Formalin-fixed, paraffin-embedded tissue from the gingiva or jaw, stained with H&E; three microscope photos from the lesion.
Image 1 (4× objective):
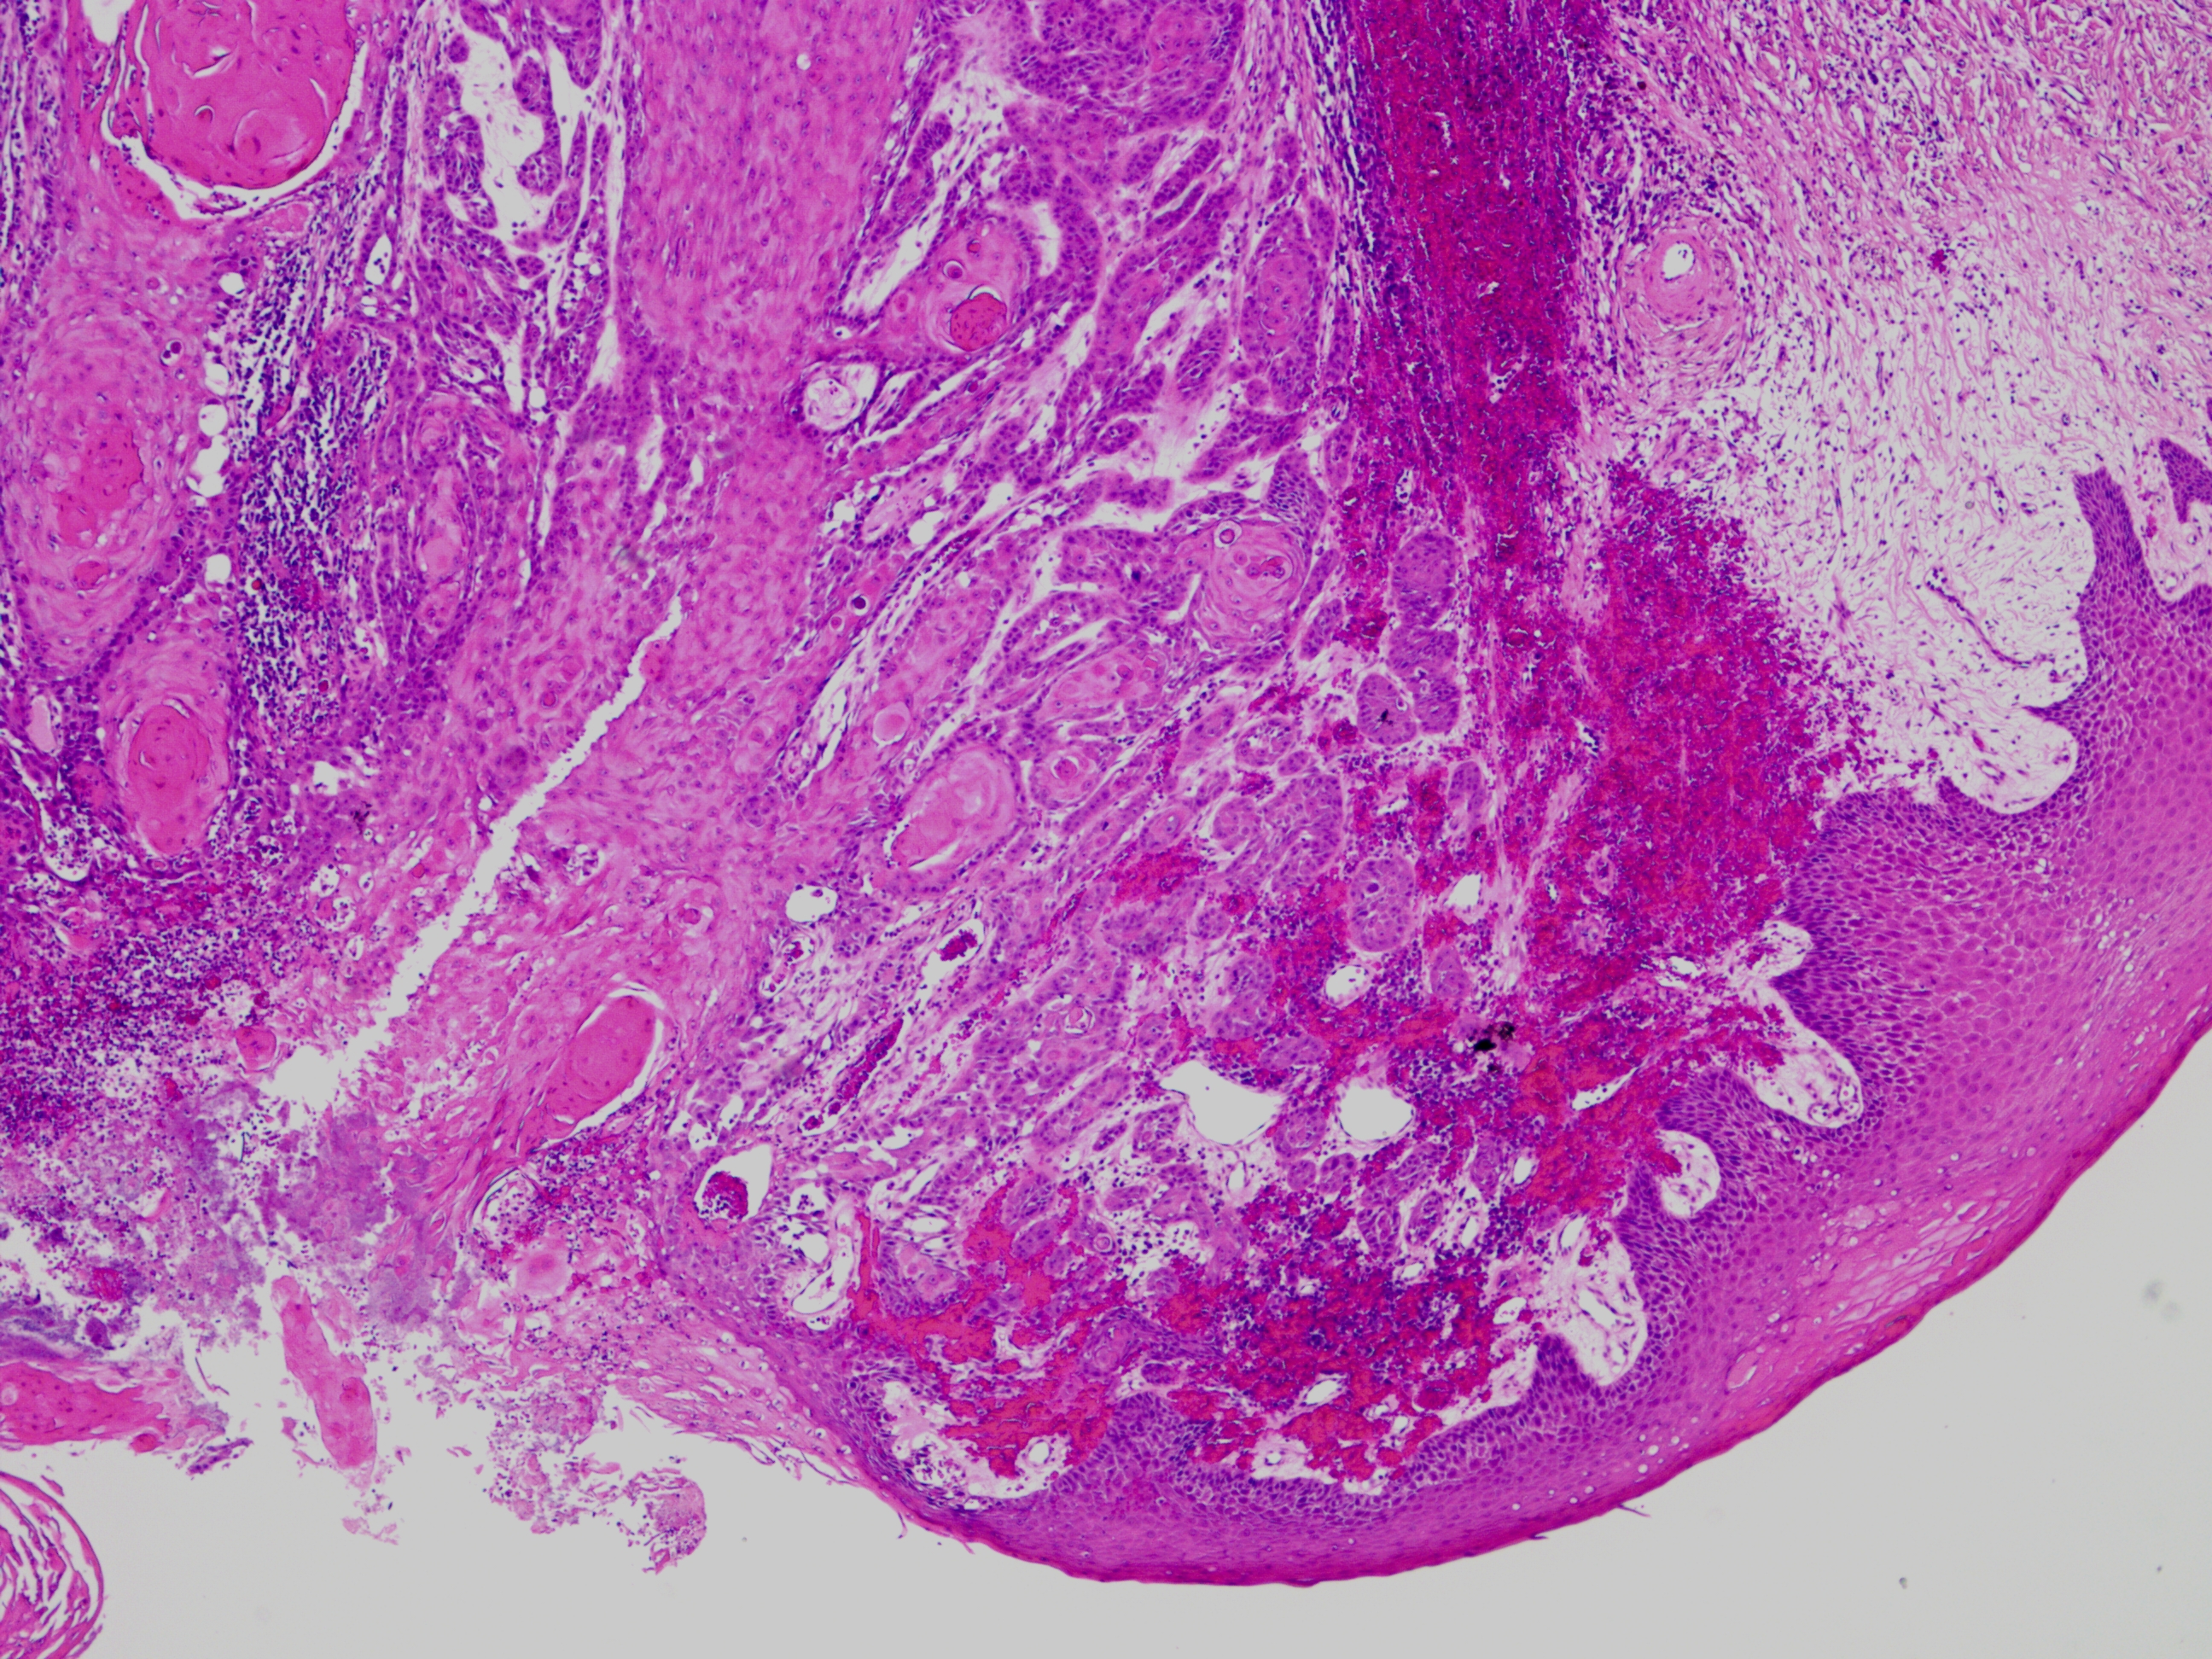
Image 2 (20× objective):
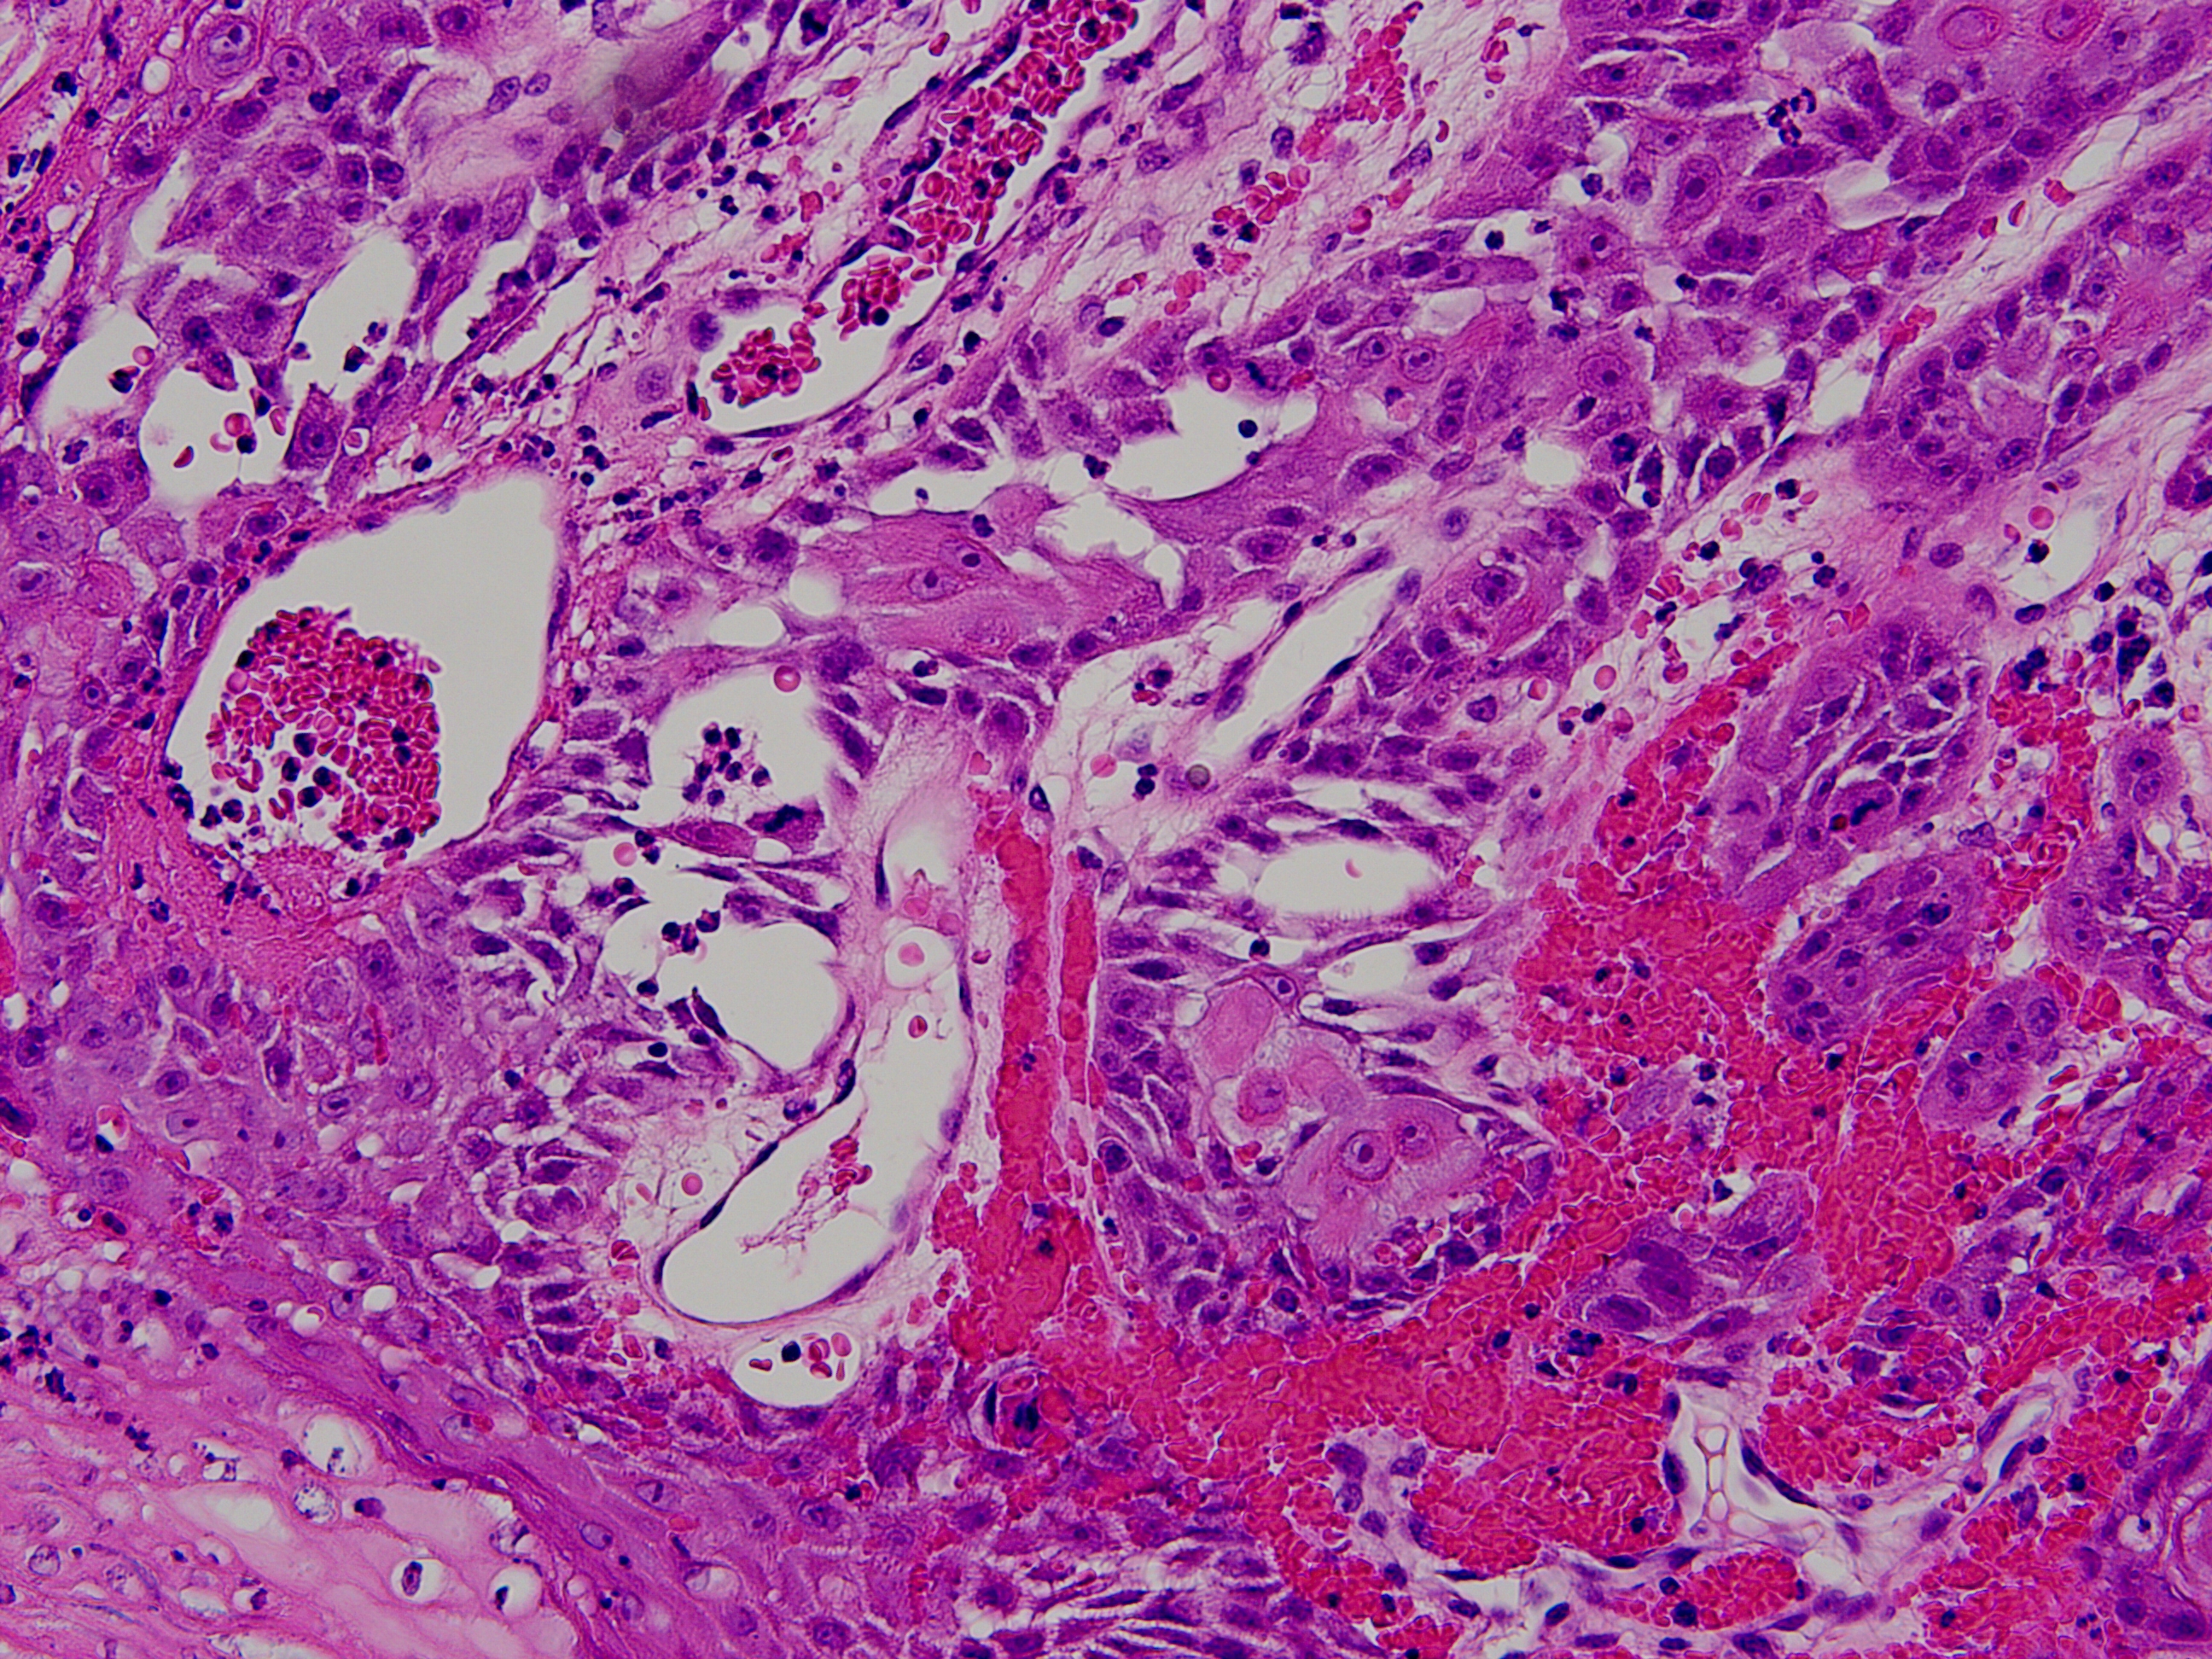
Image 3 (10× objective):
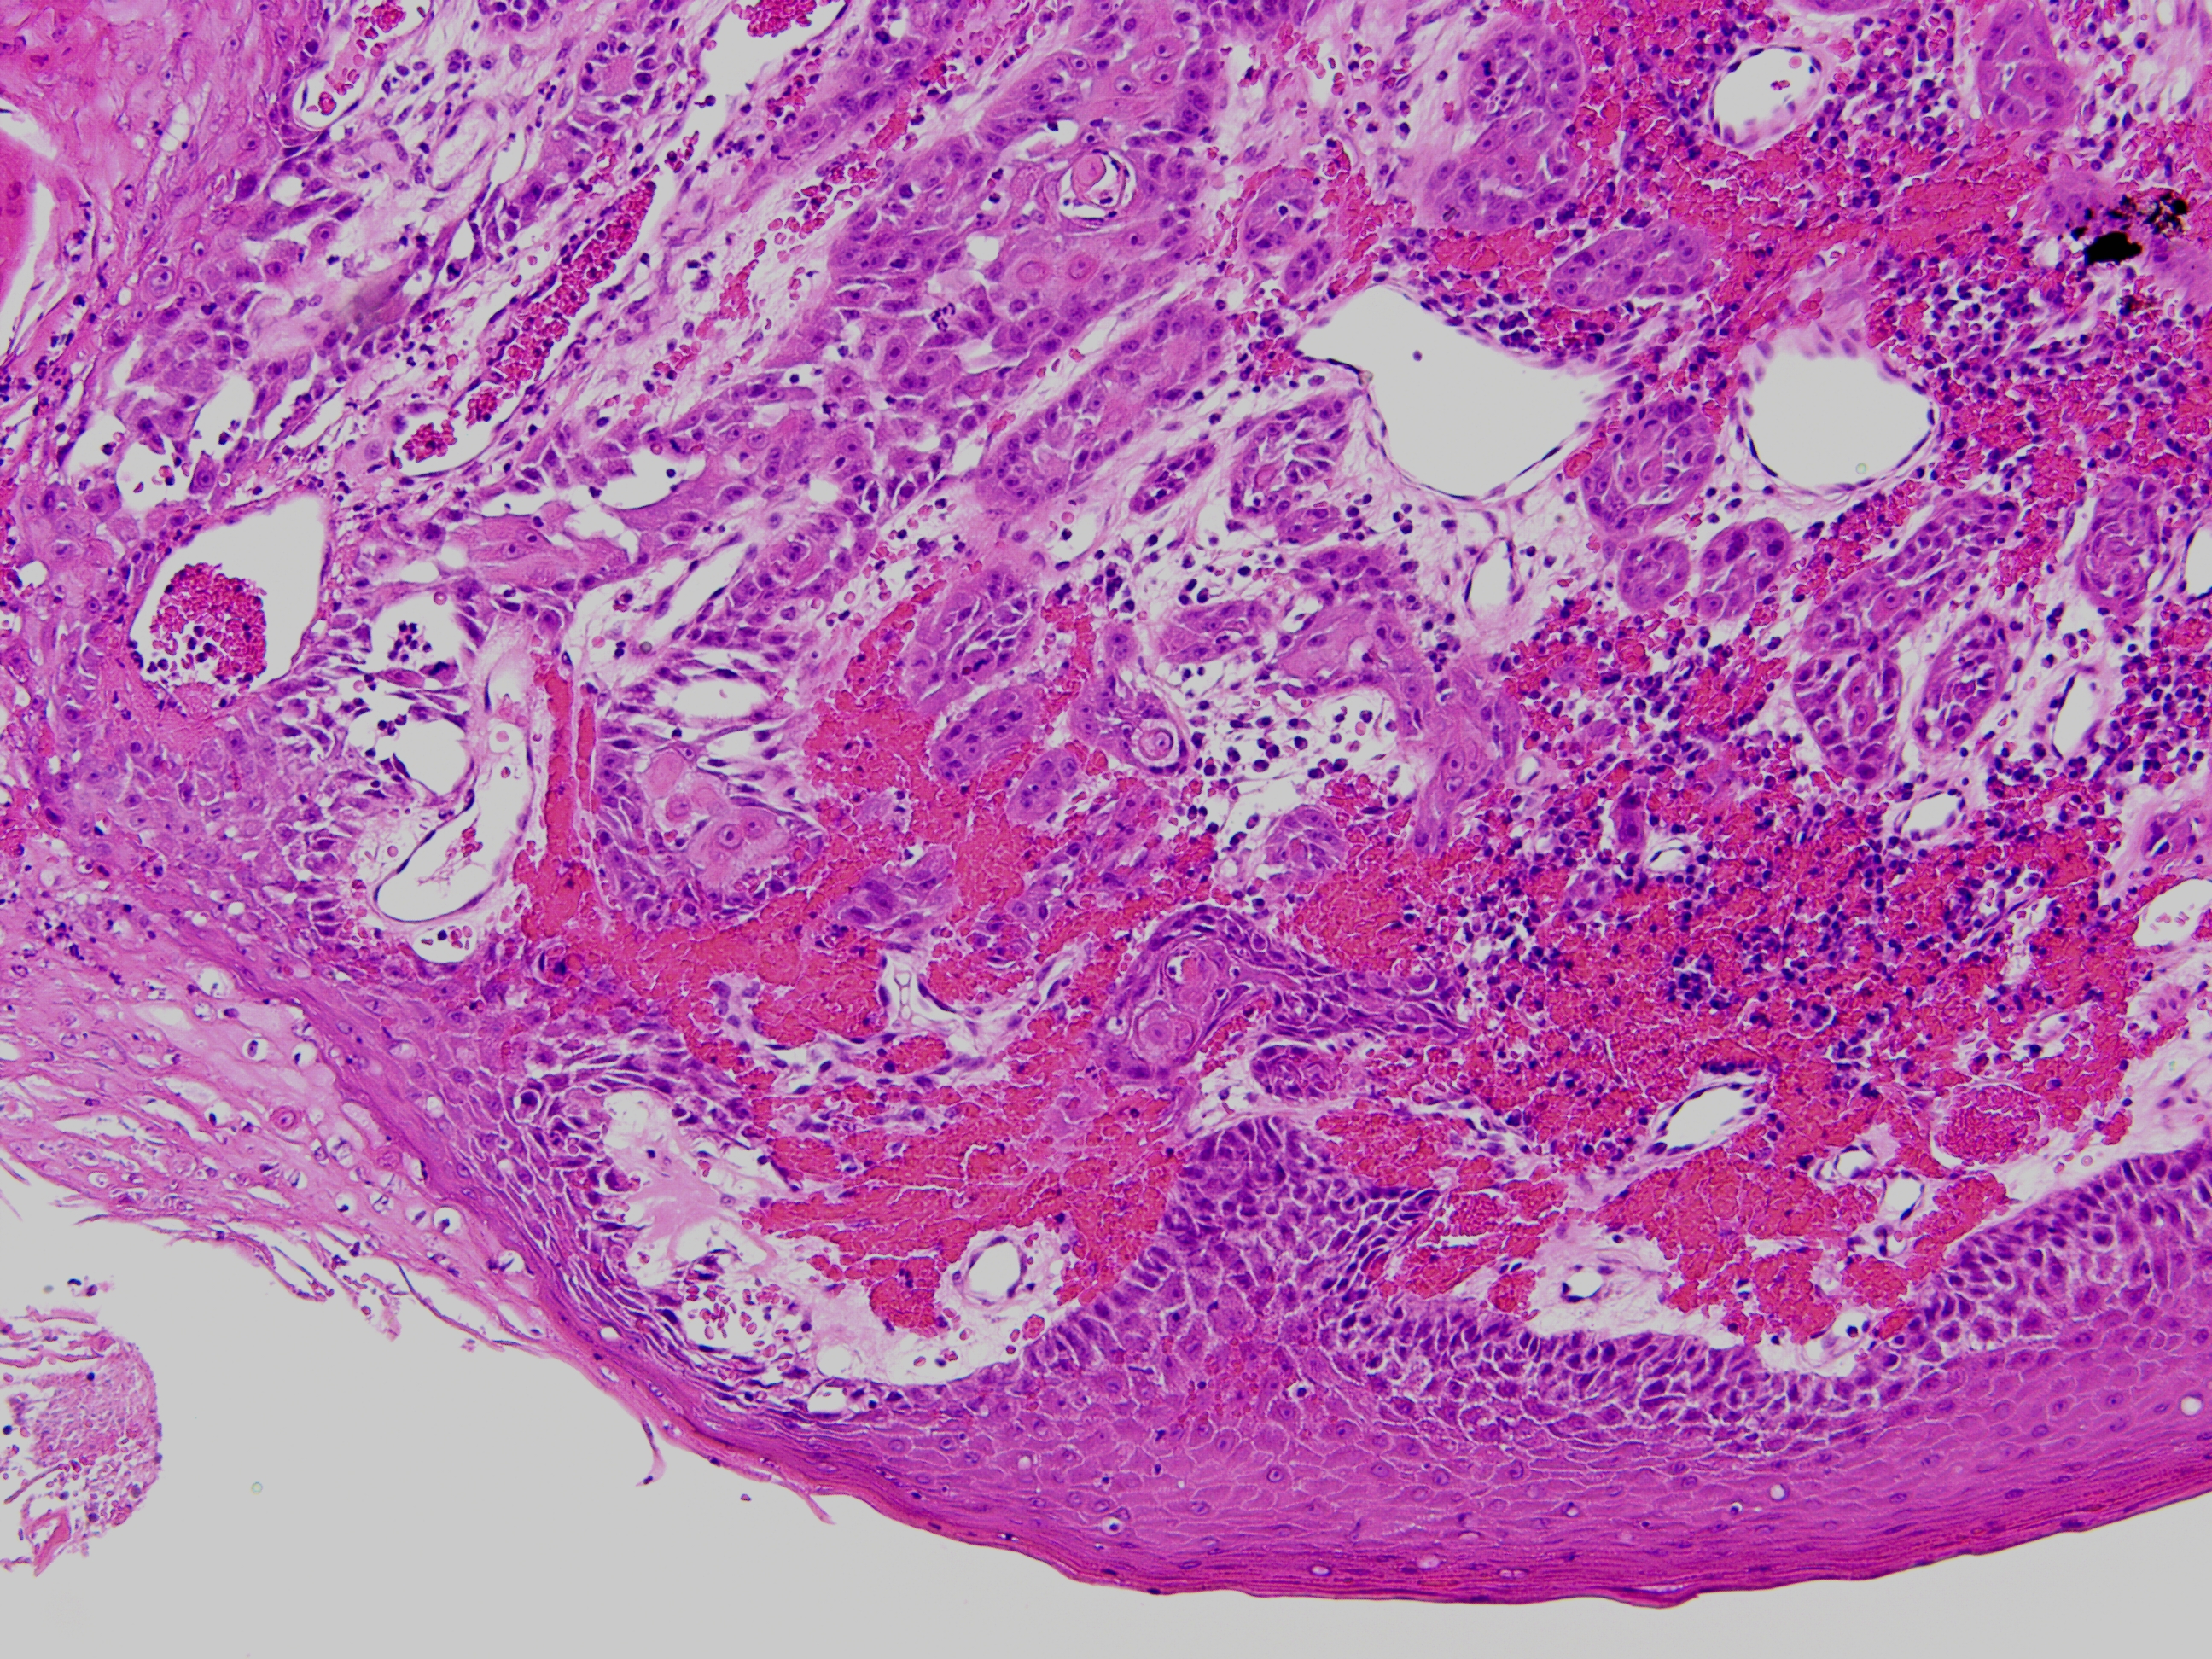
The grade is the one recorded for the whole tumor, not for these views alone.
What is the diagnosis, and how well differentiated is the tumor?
Squamous cell carcinoma (SCC), well differentiated.